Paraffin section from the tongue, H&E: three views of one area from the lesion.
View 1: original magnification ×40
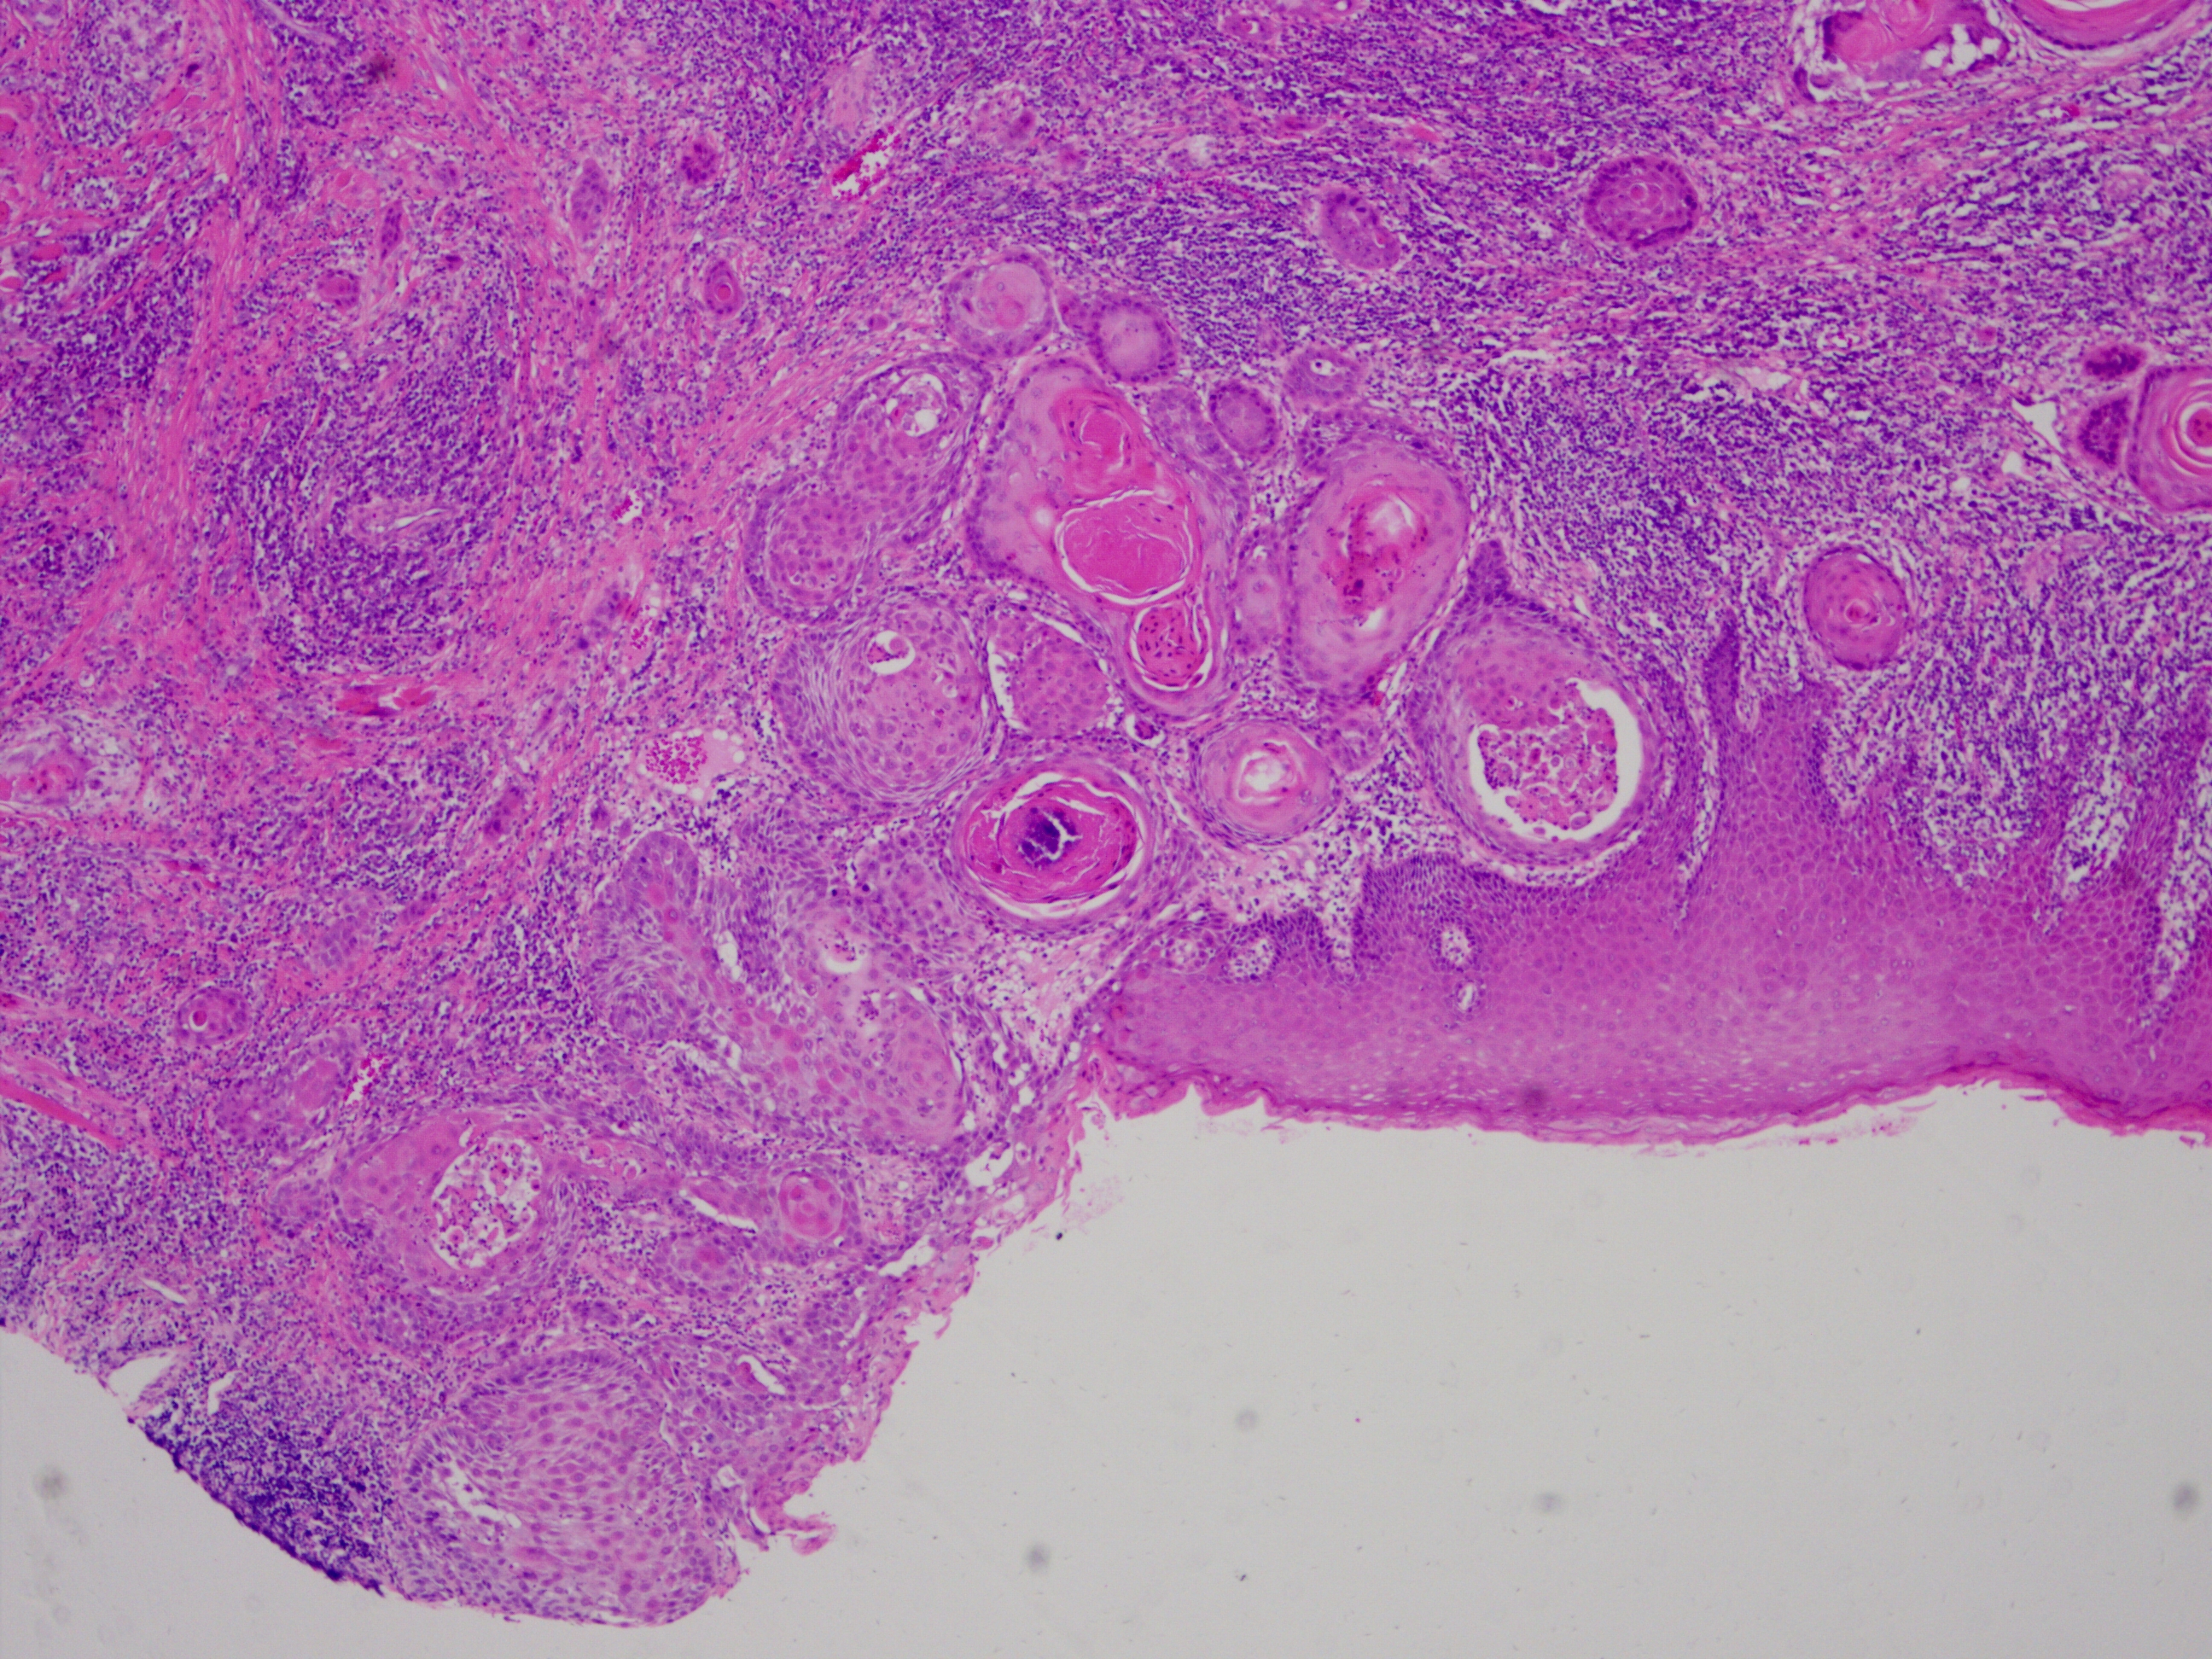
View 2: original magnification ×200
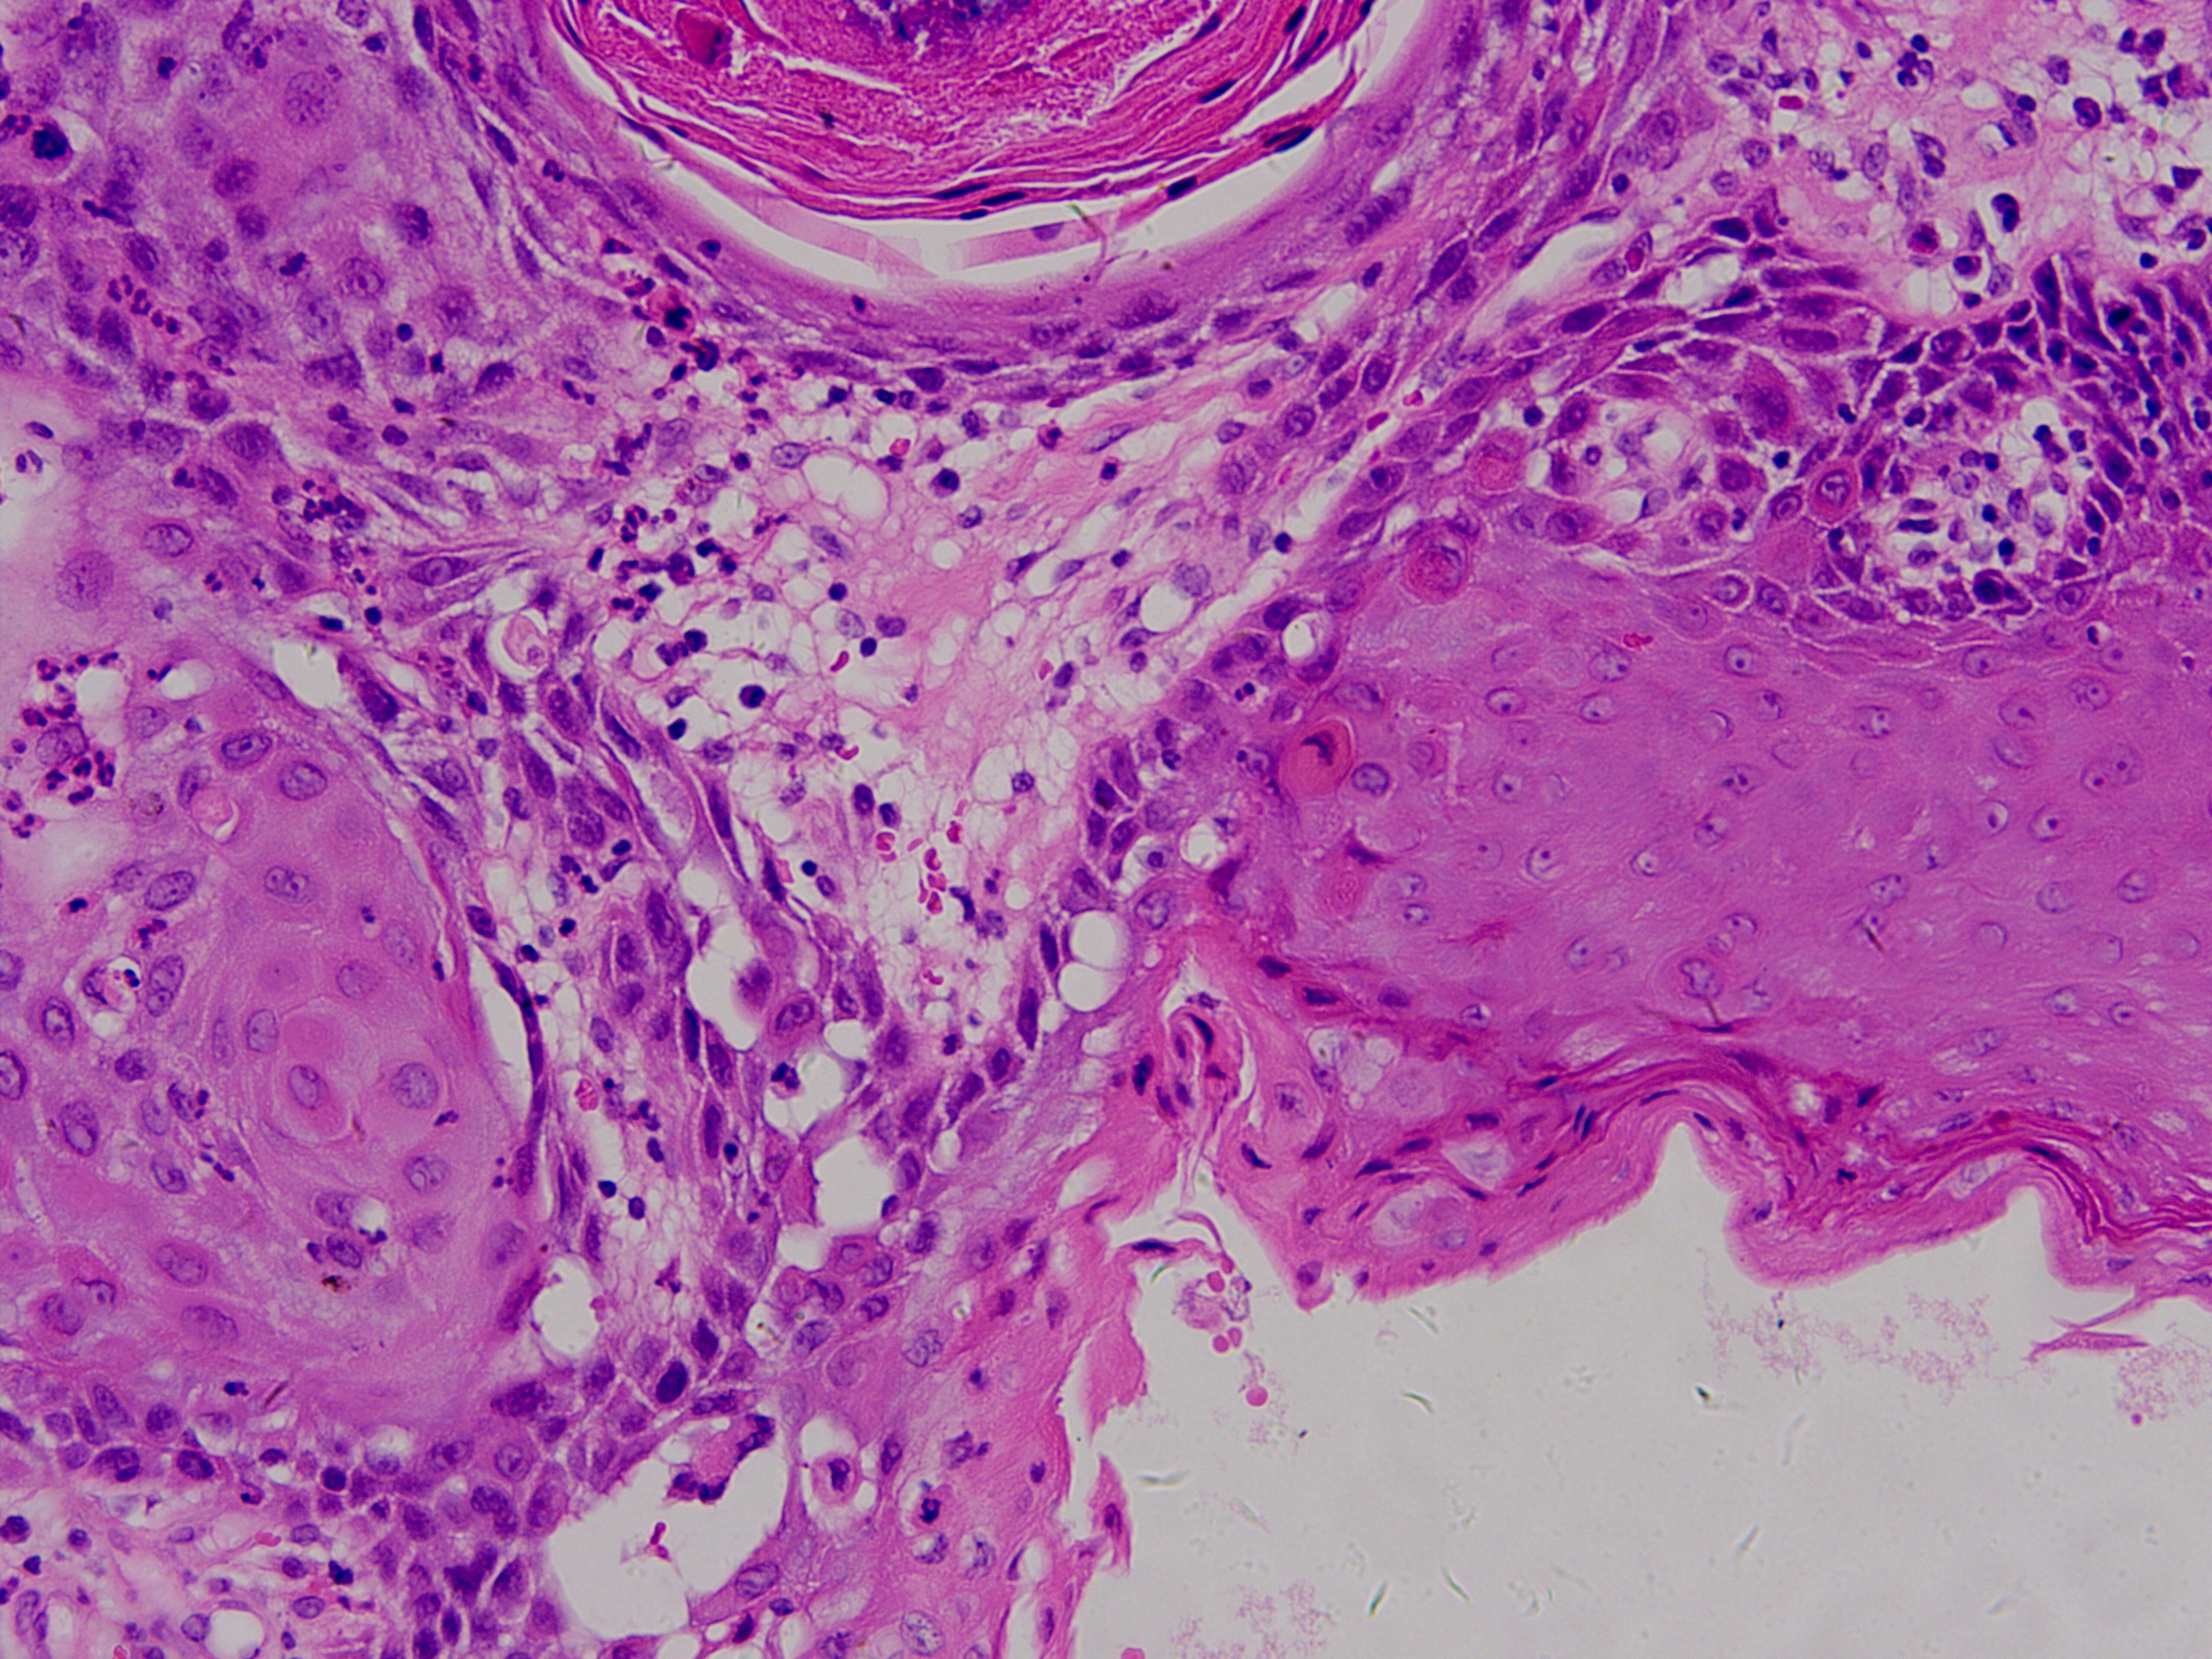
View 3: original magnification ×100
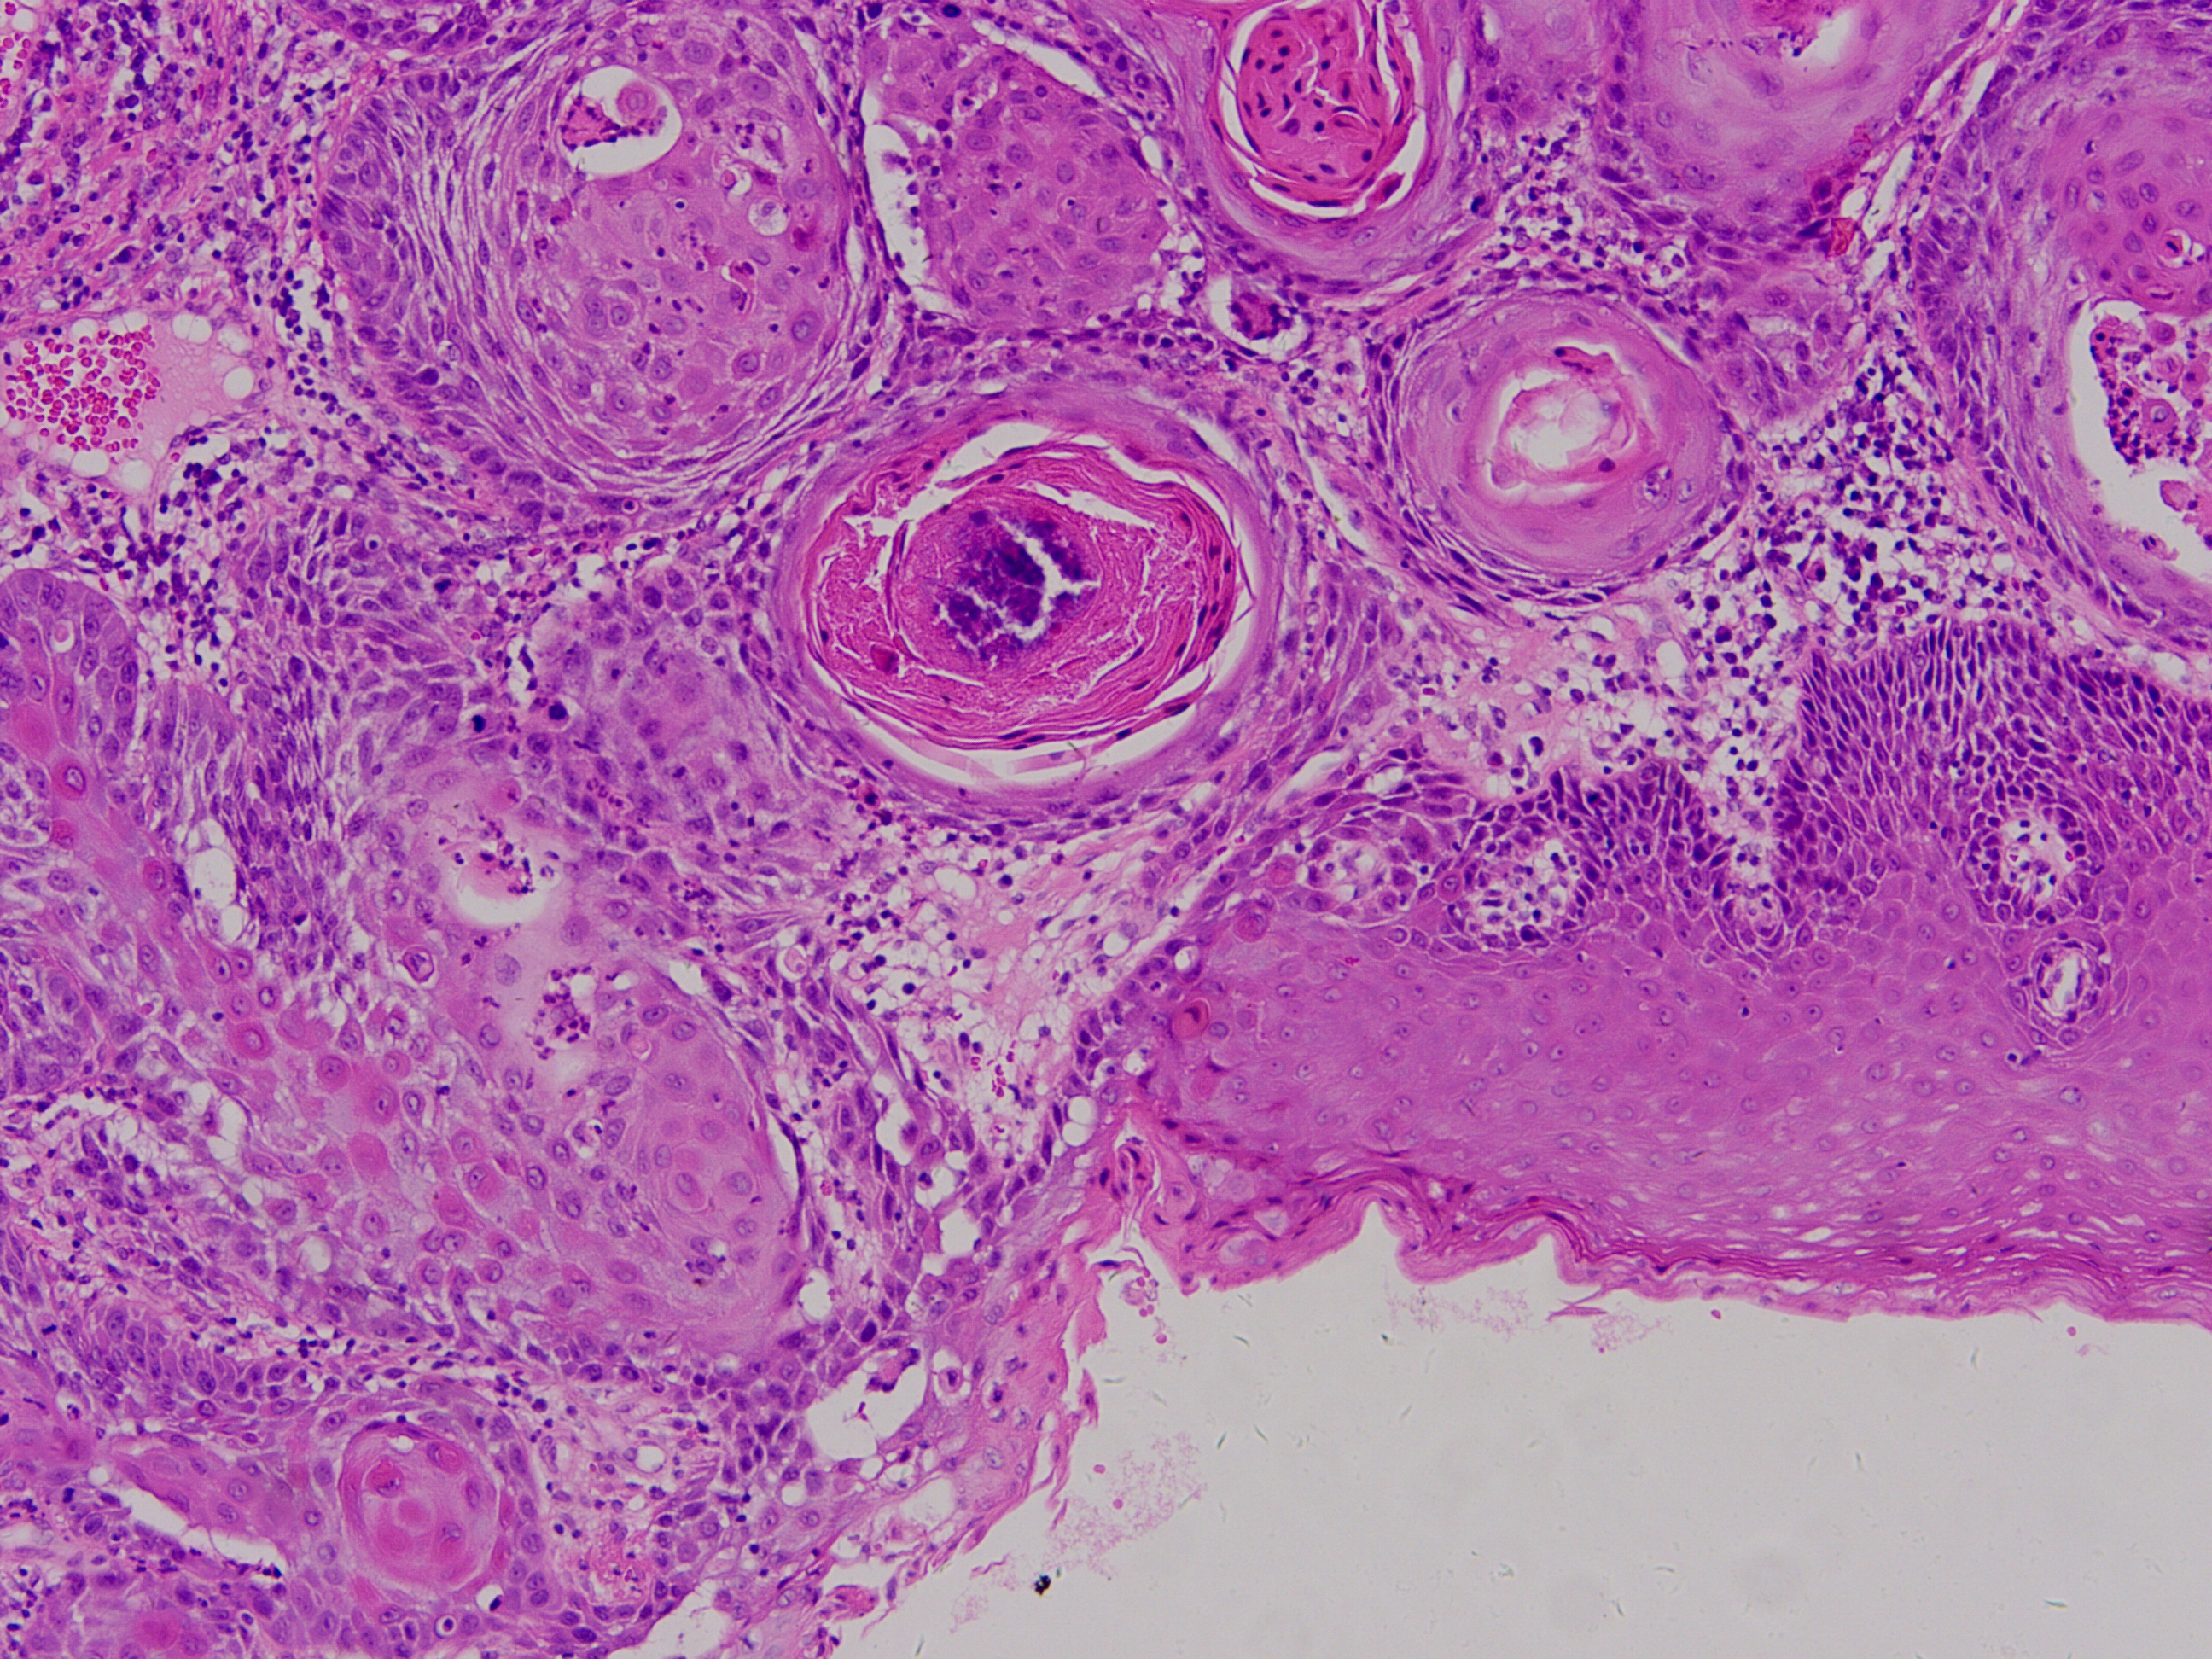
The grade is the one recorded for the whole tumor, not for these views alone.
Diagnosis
Moderately differentiated oral squamous cell carcinoma.